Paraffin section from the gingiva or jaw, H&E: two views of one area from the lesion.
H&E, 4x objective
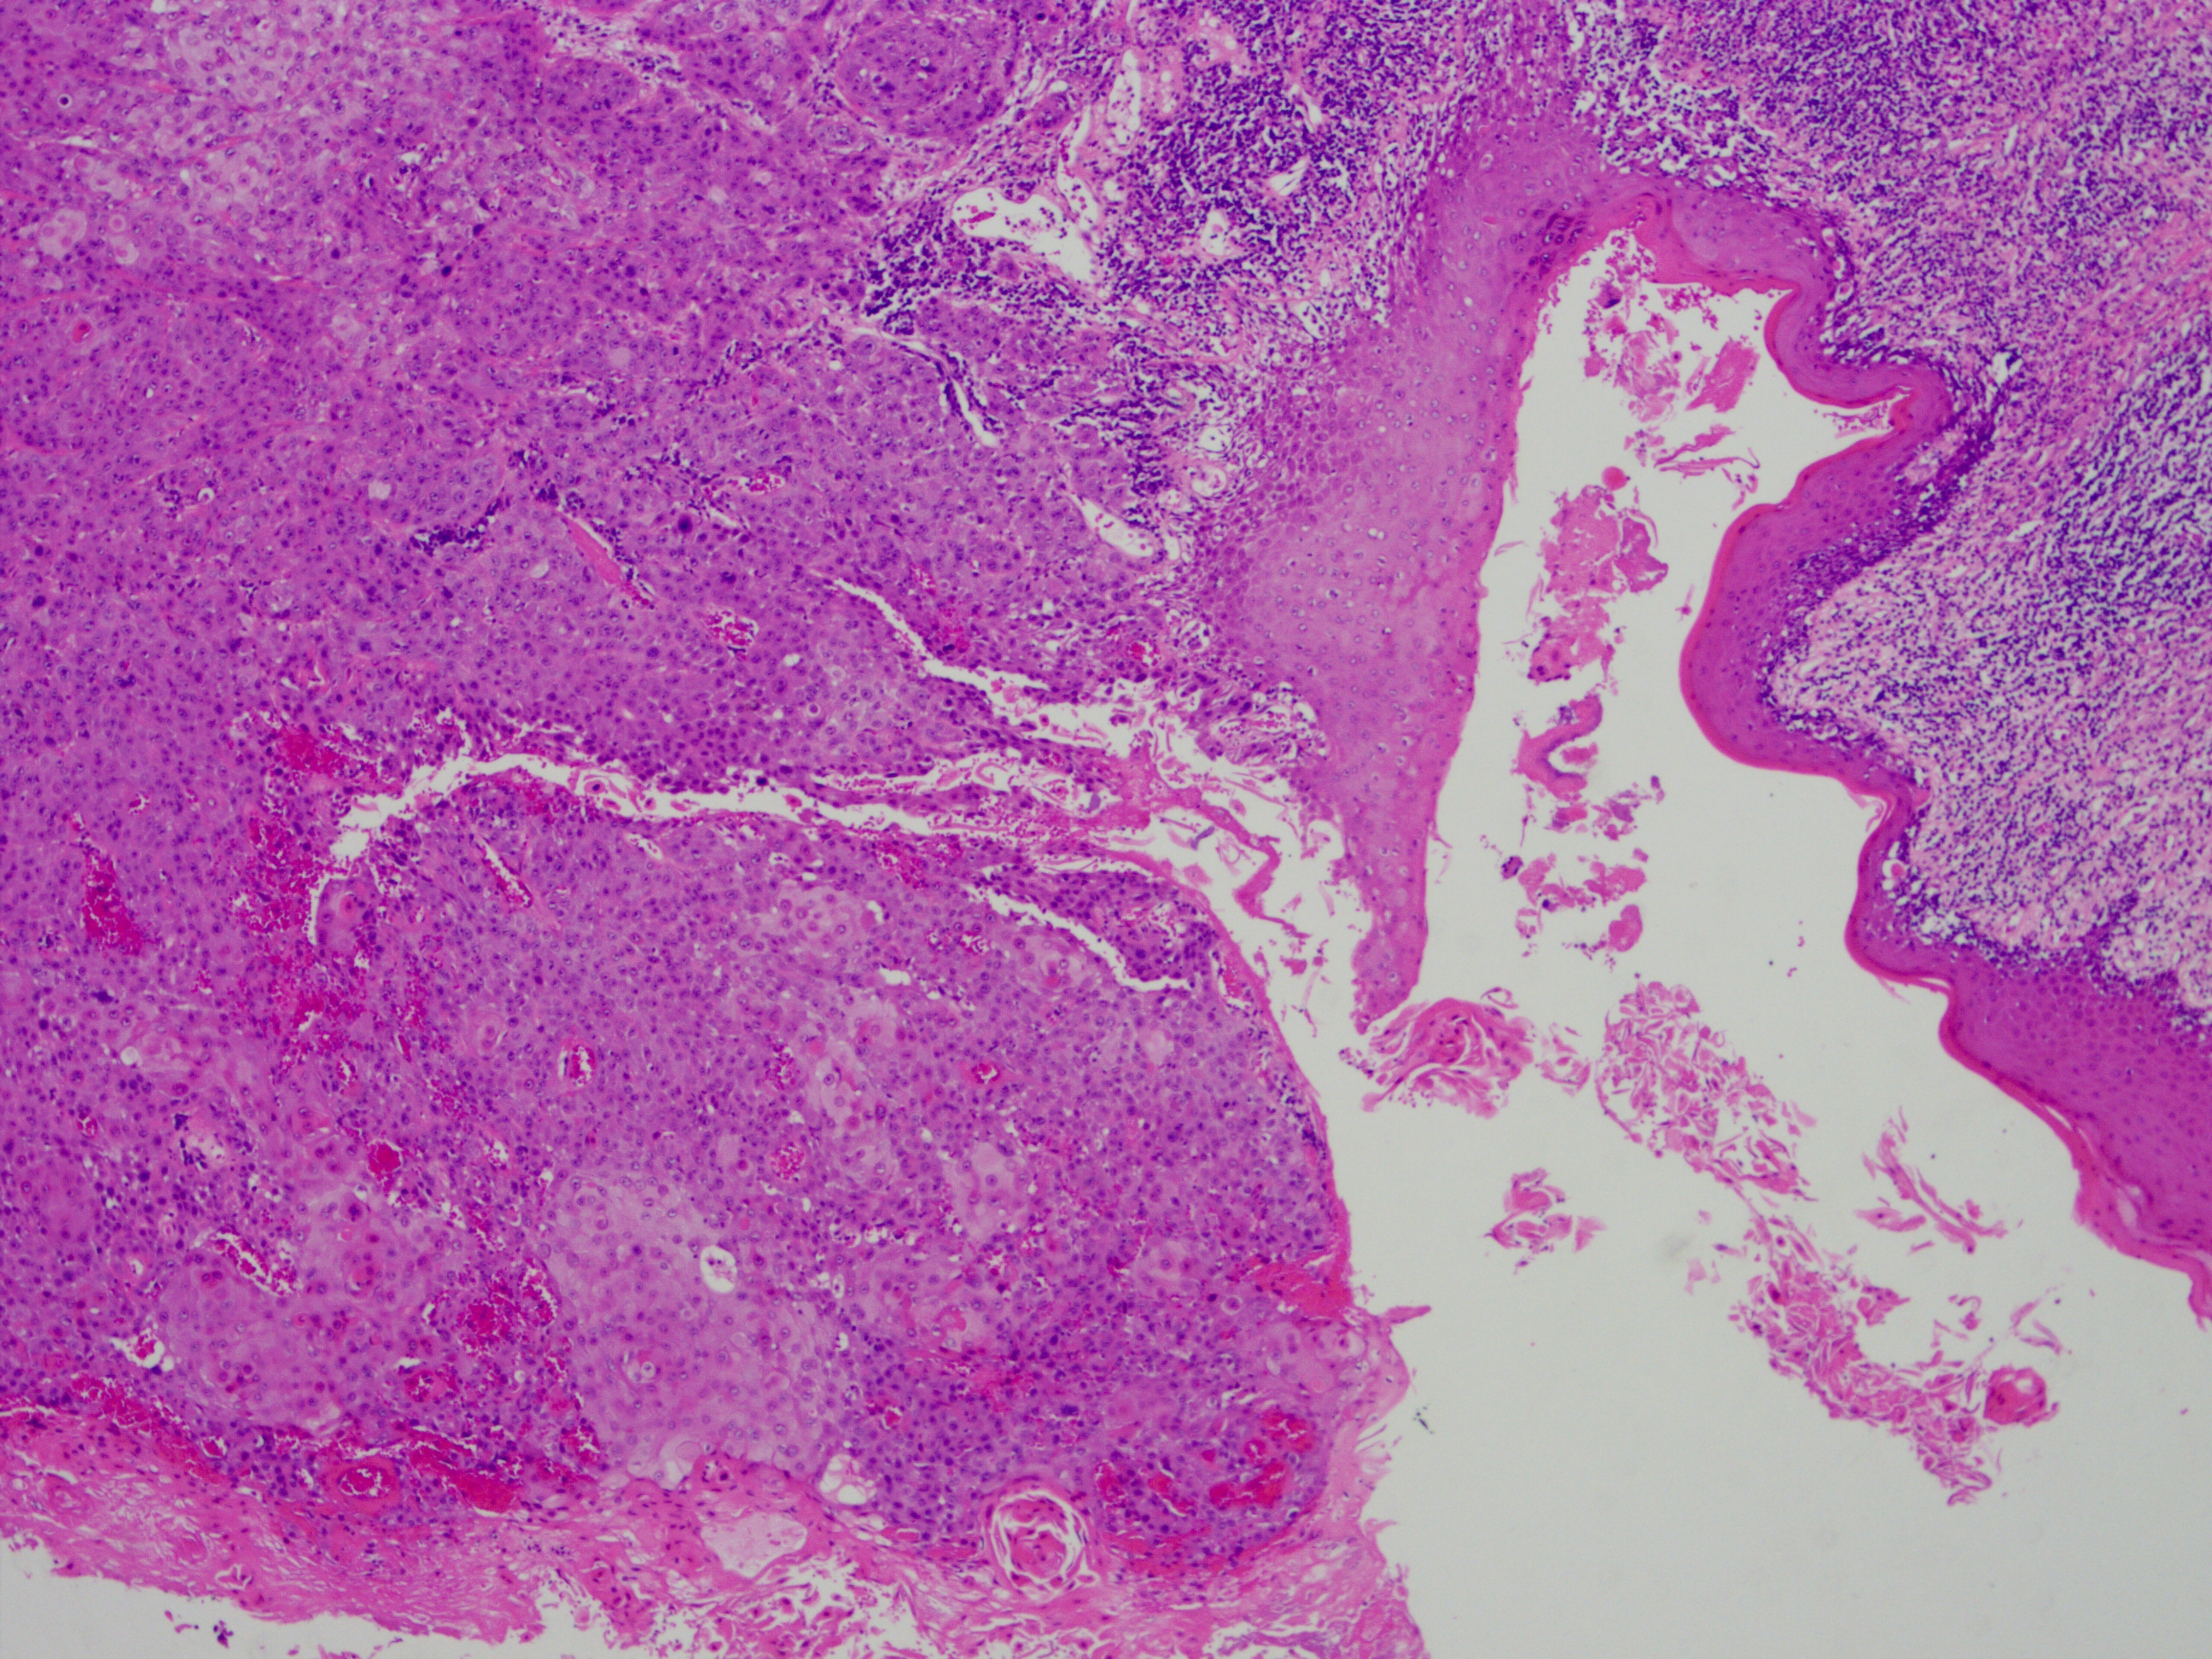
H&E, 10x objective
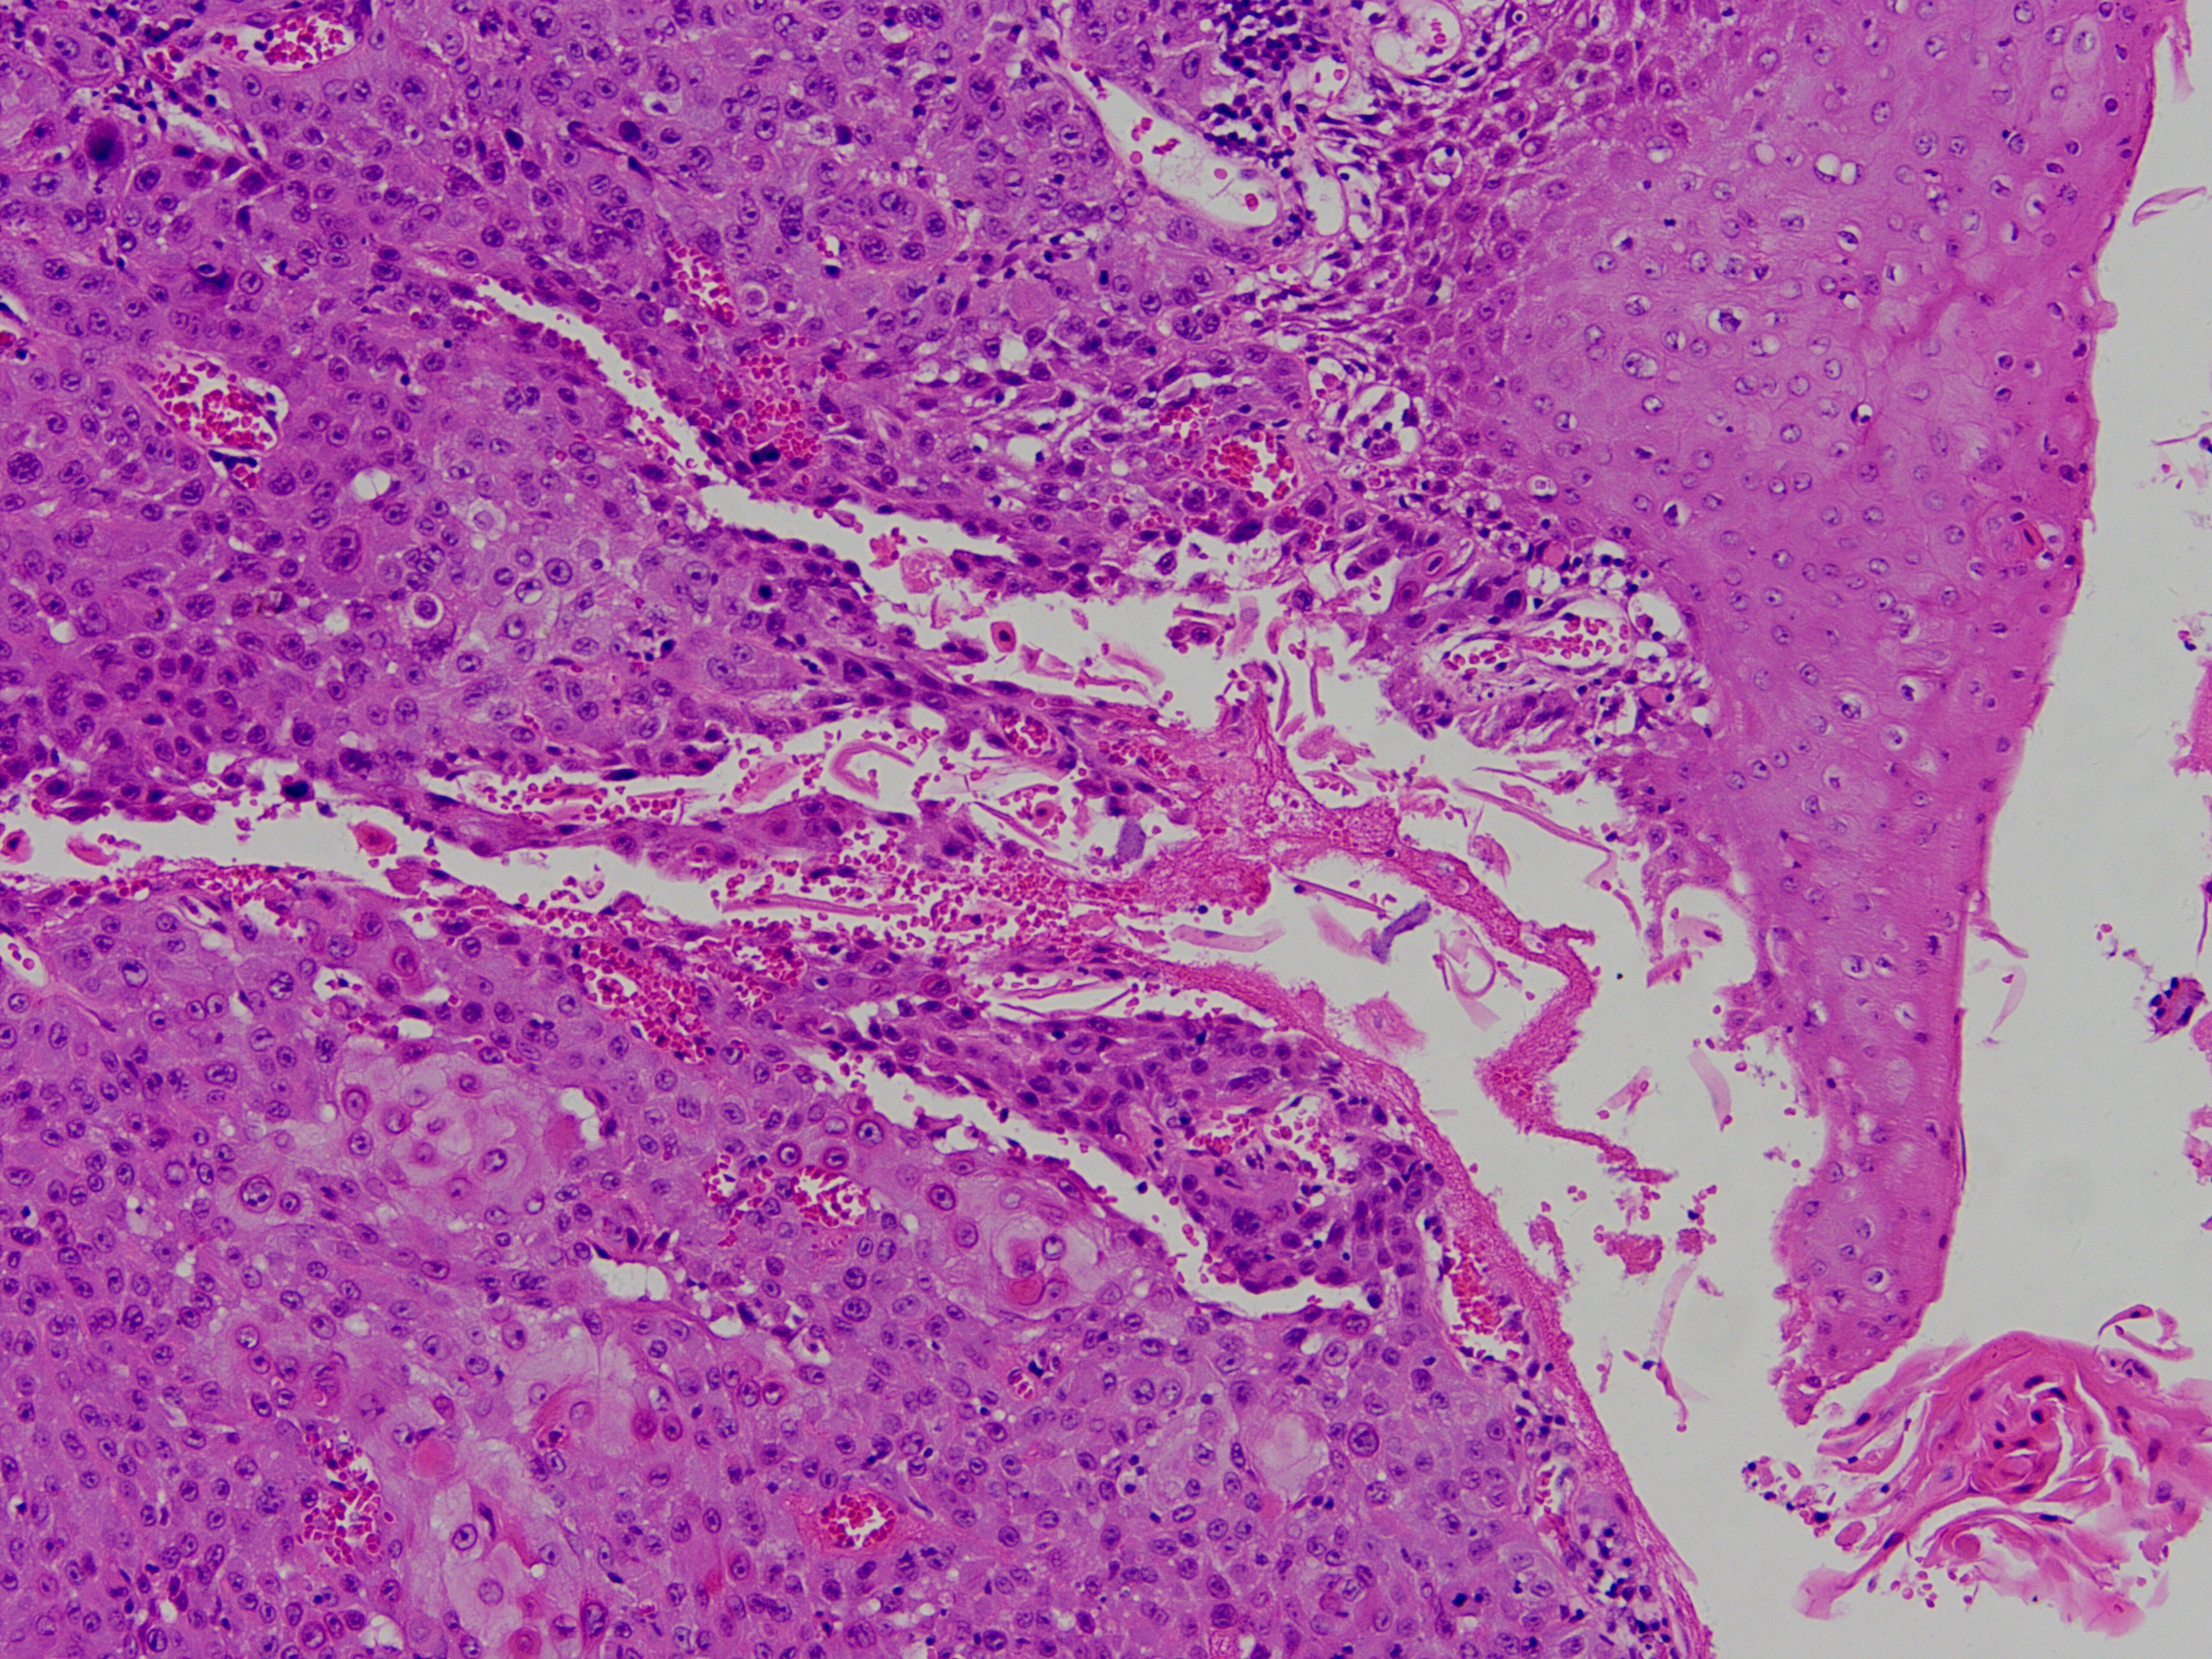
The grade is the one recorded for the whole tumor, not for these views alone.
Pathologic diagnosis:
Moderately differentiated oral squamous cell carcinoma.